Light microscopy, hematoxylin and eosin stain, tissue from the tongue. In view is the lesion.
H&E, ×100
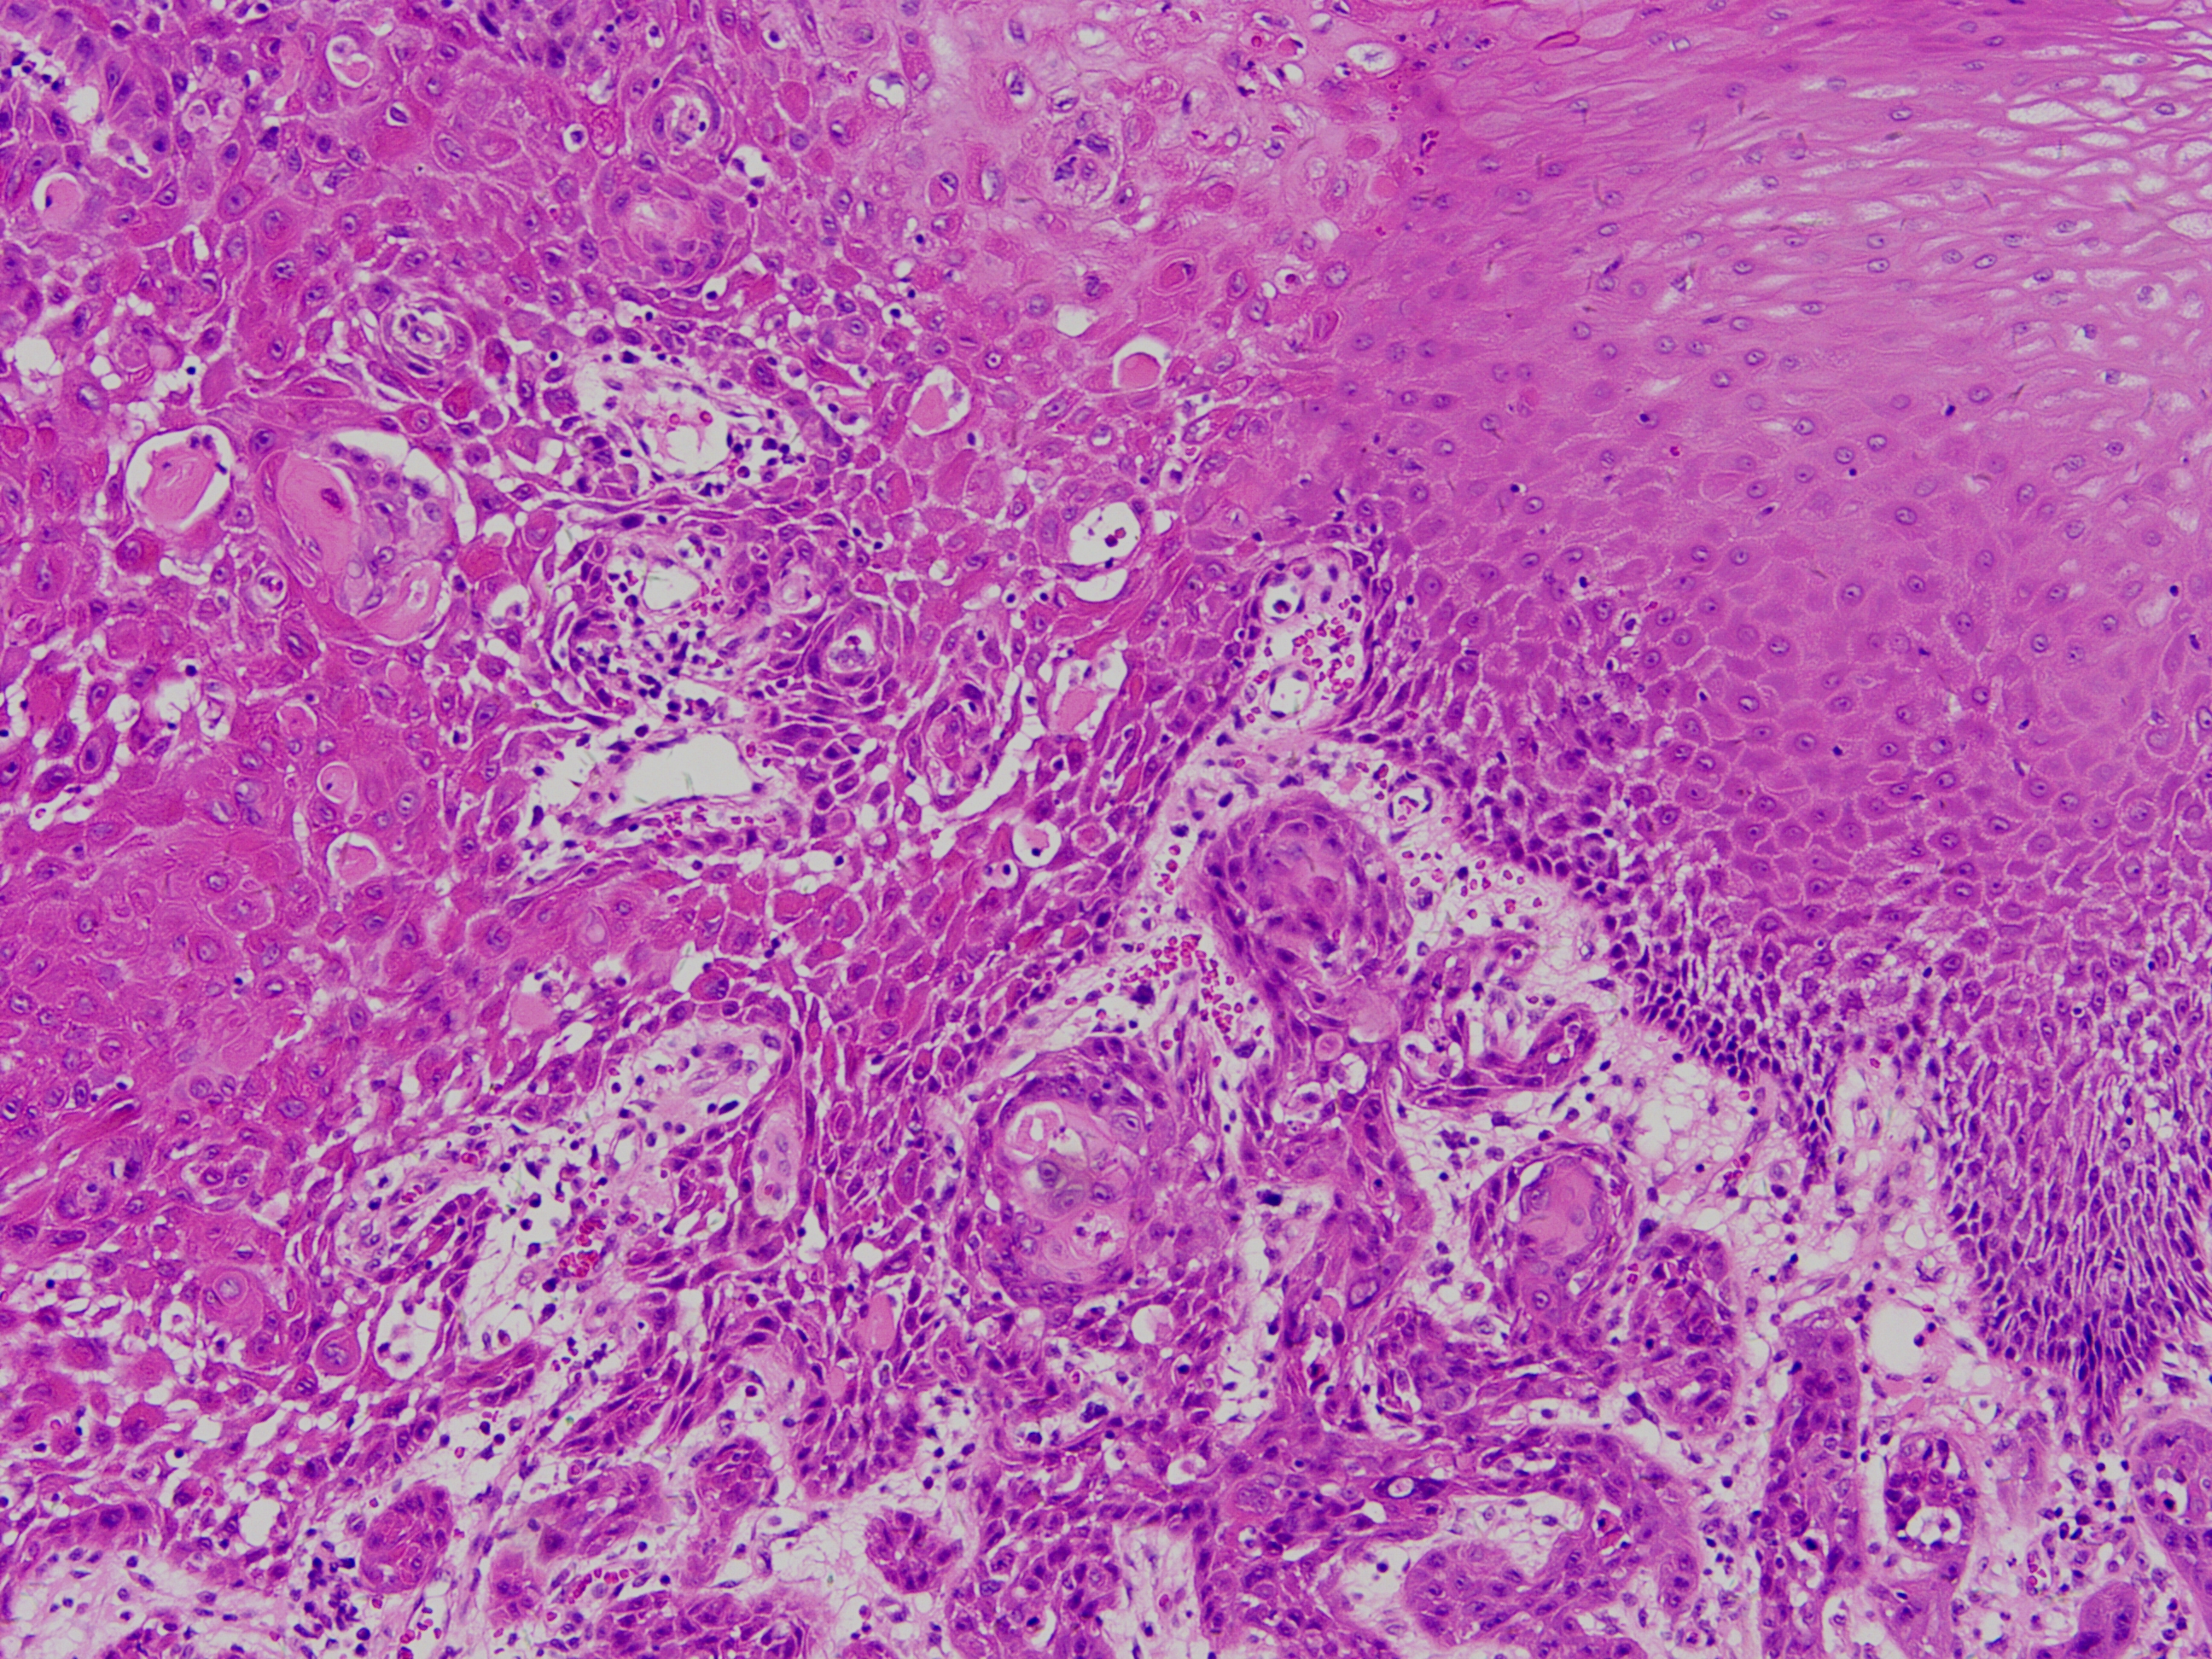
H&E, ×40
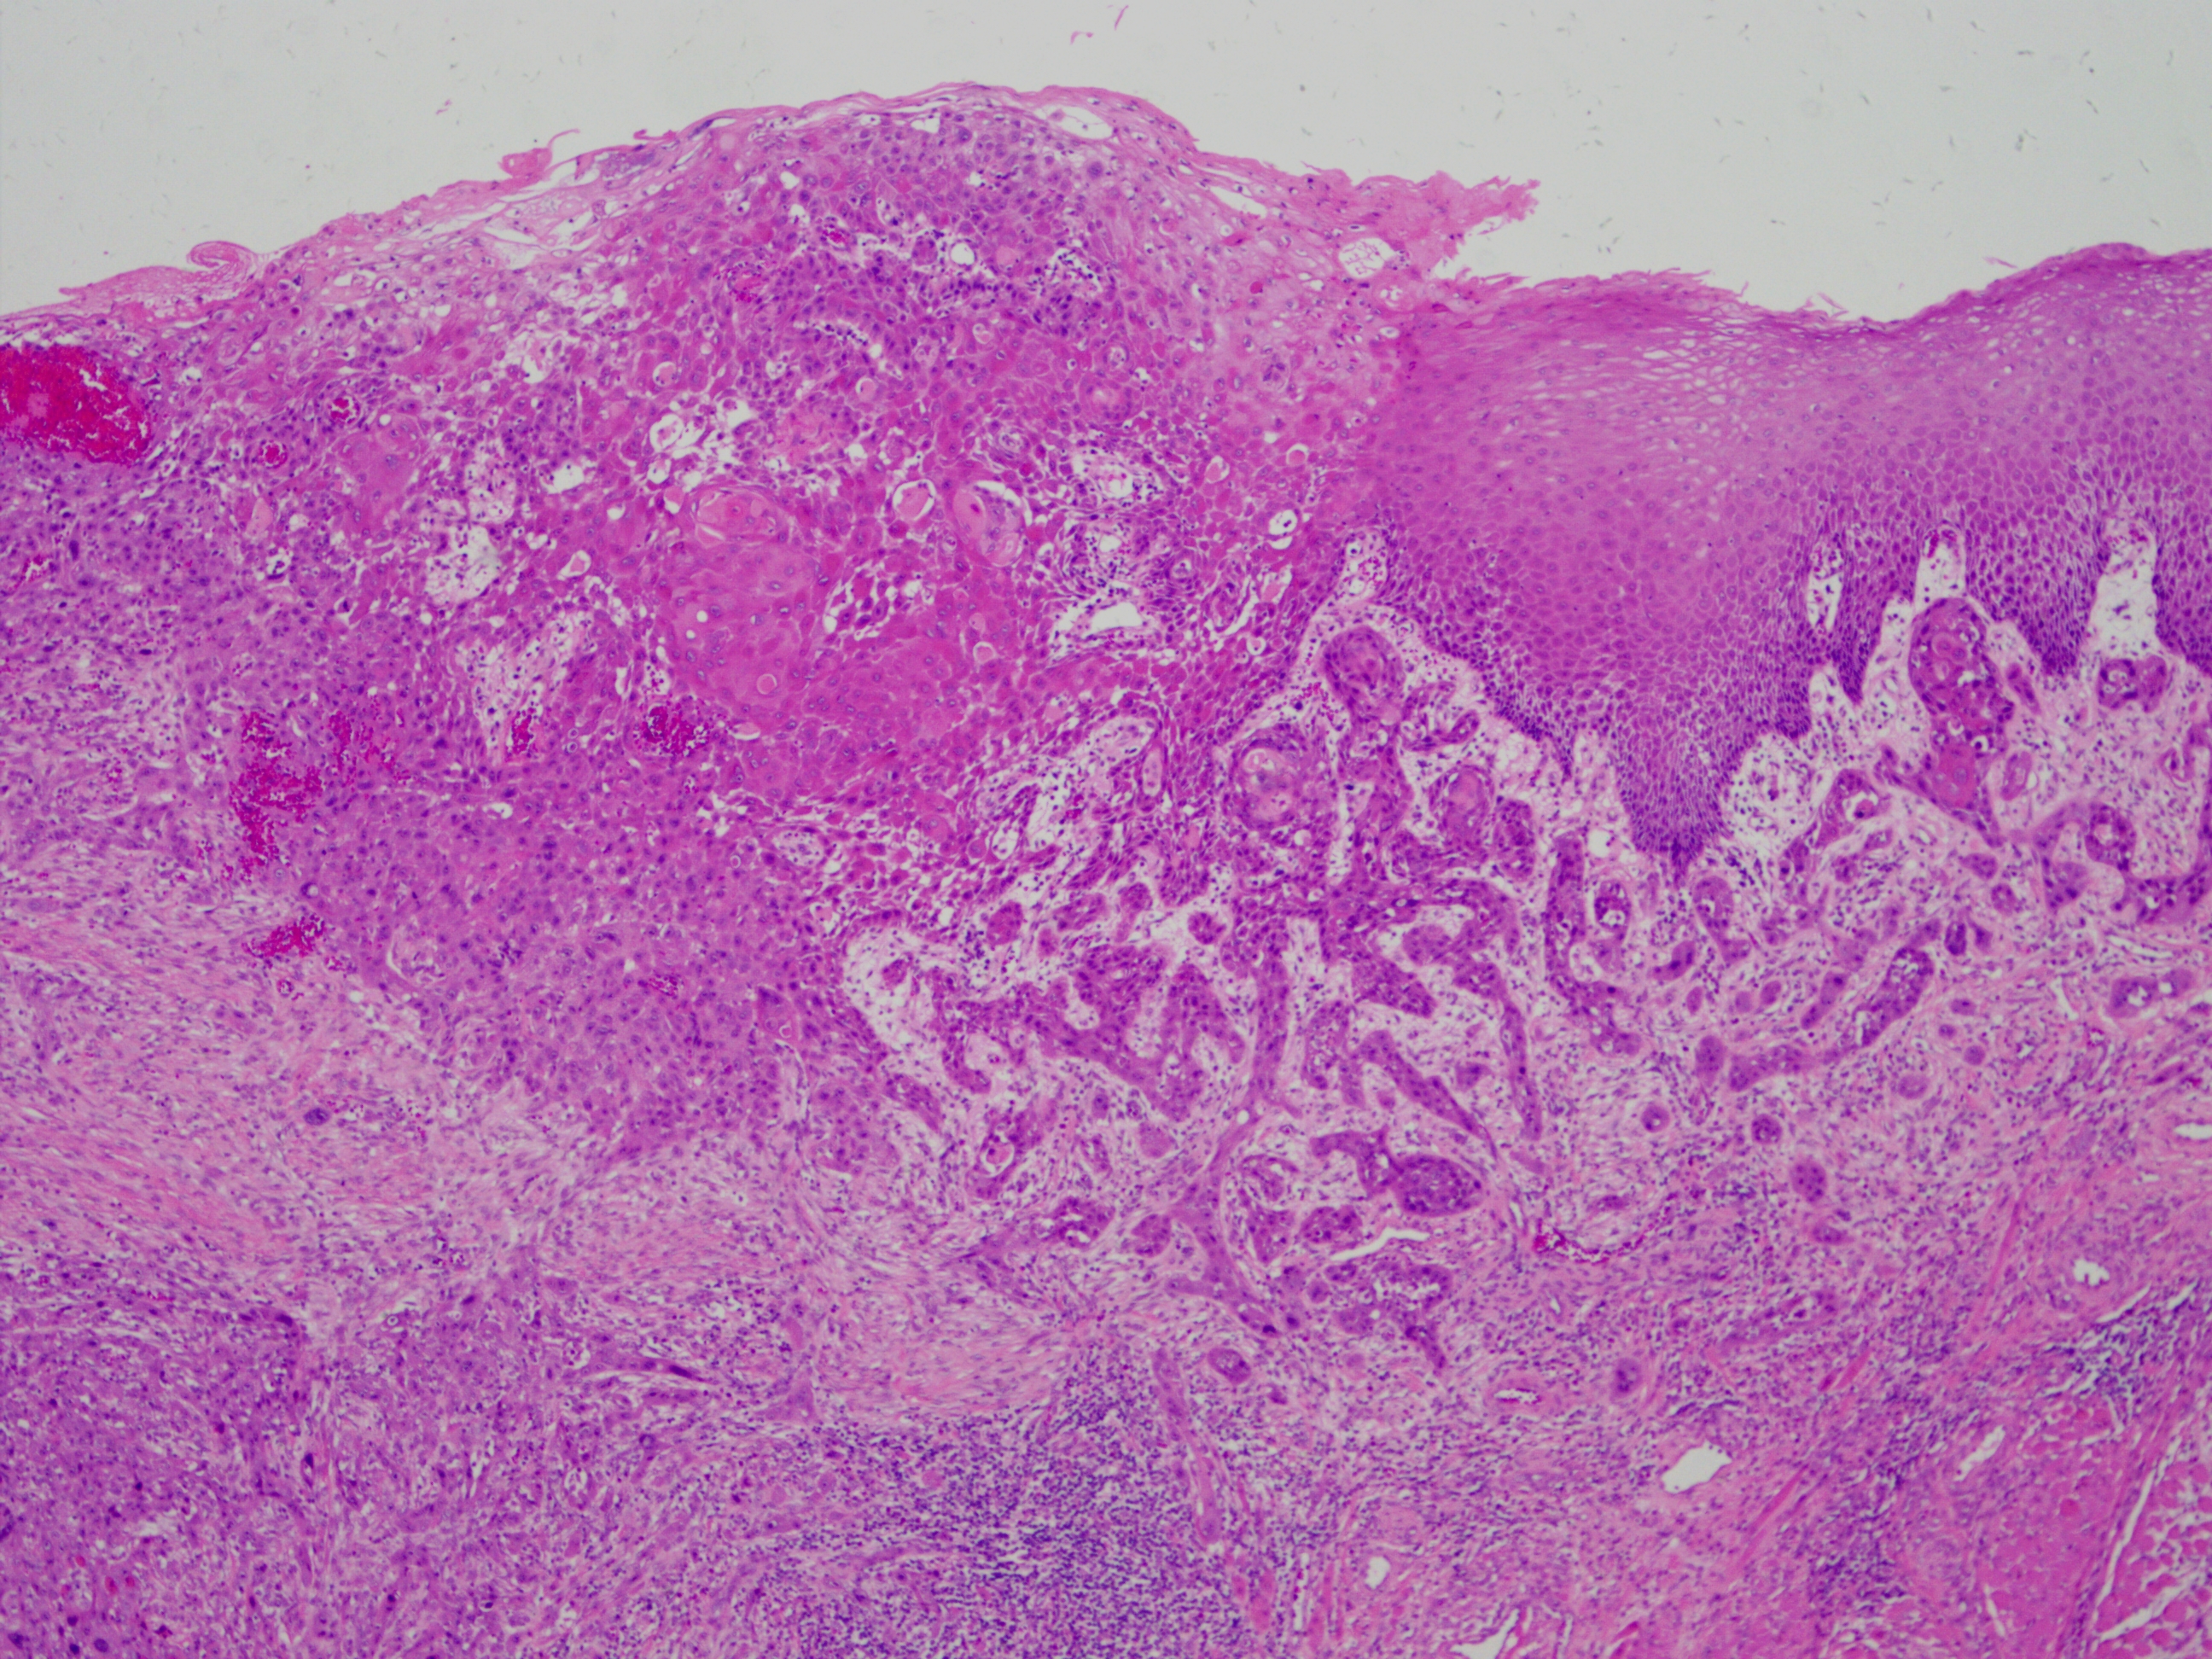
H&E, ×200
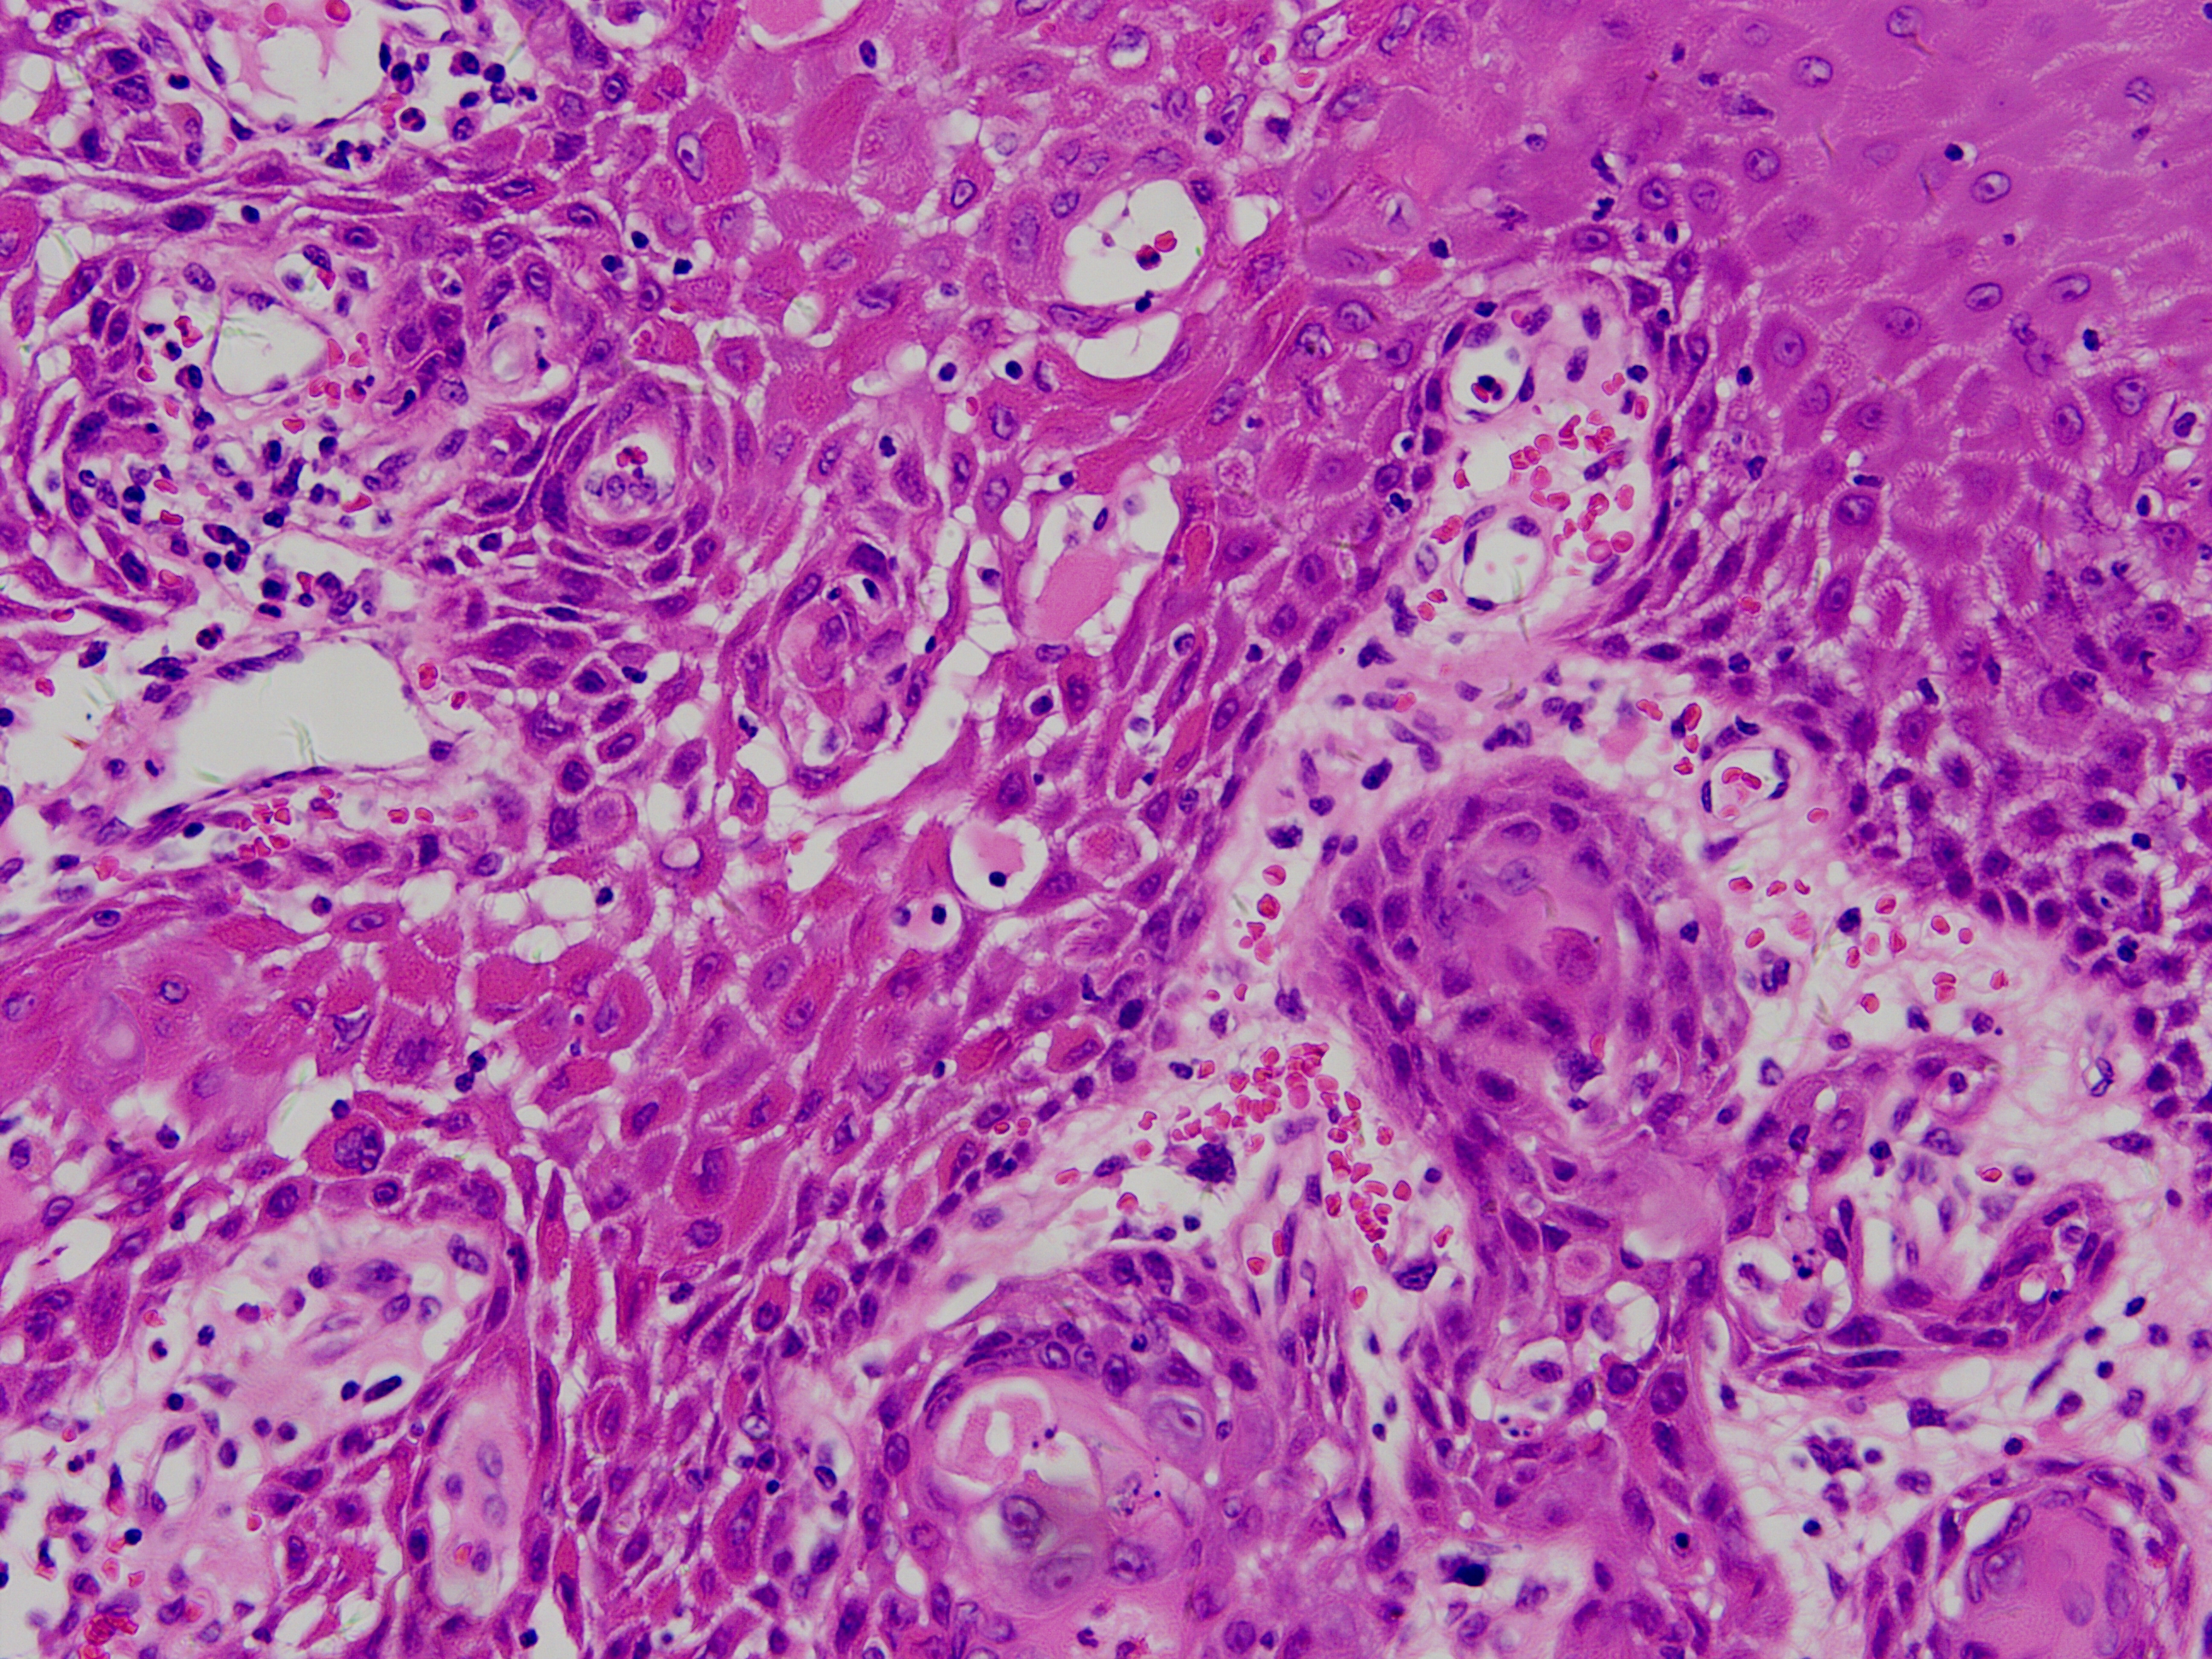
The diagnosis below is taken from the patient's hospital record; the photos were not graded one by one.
The diagnosis is poorly differentiated oral squamous cell carcinoma.